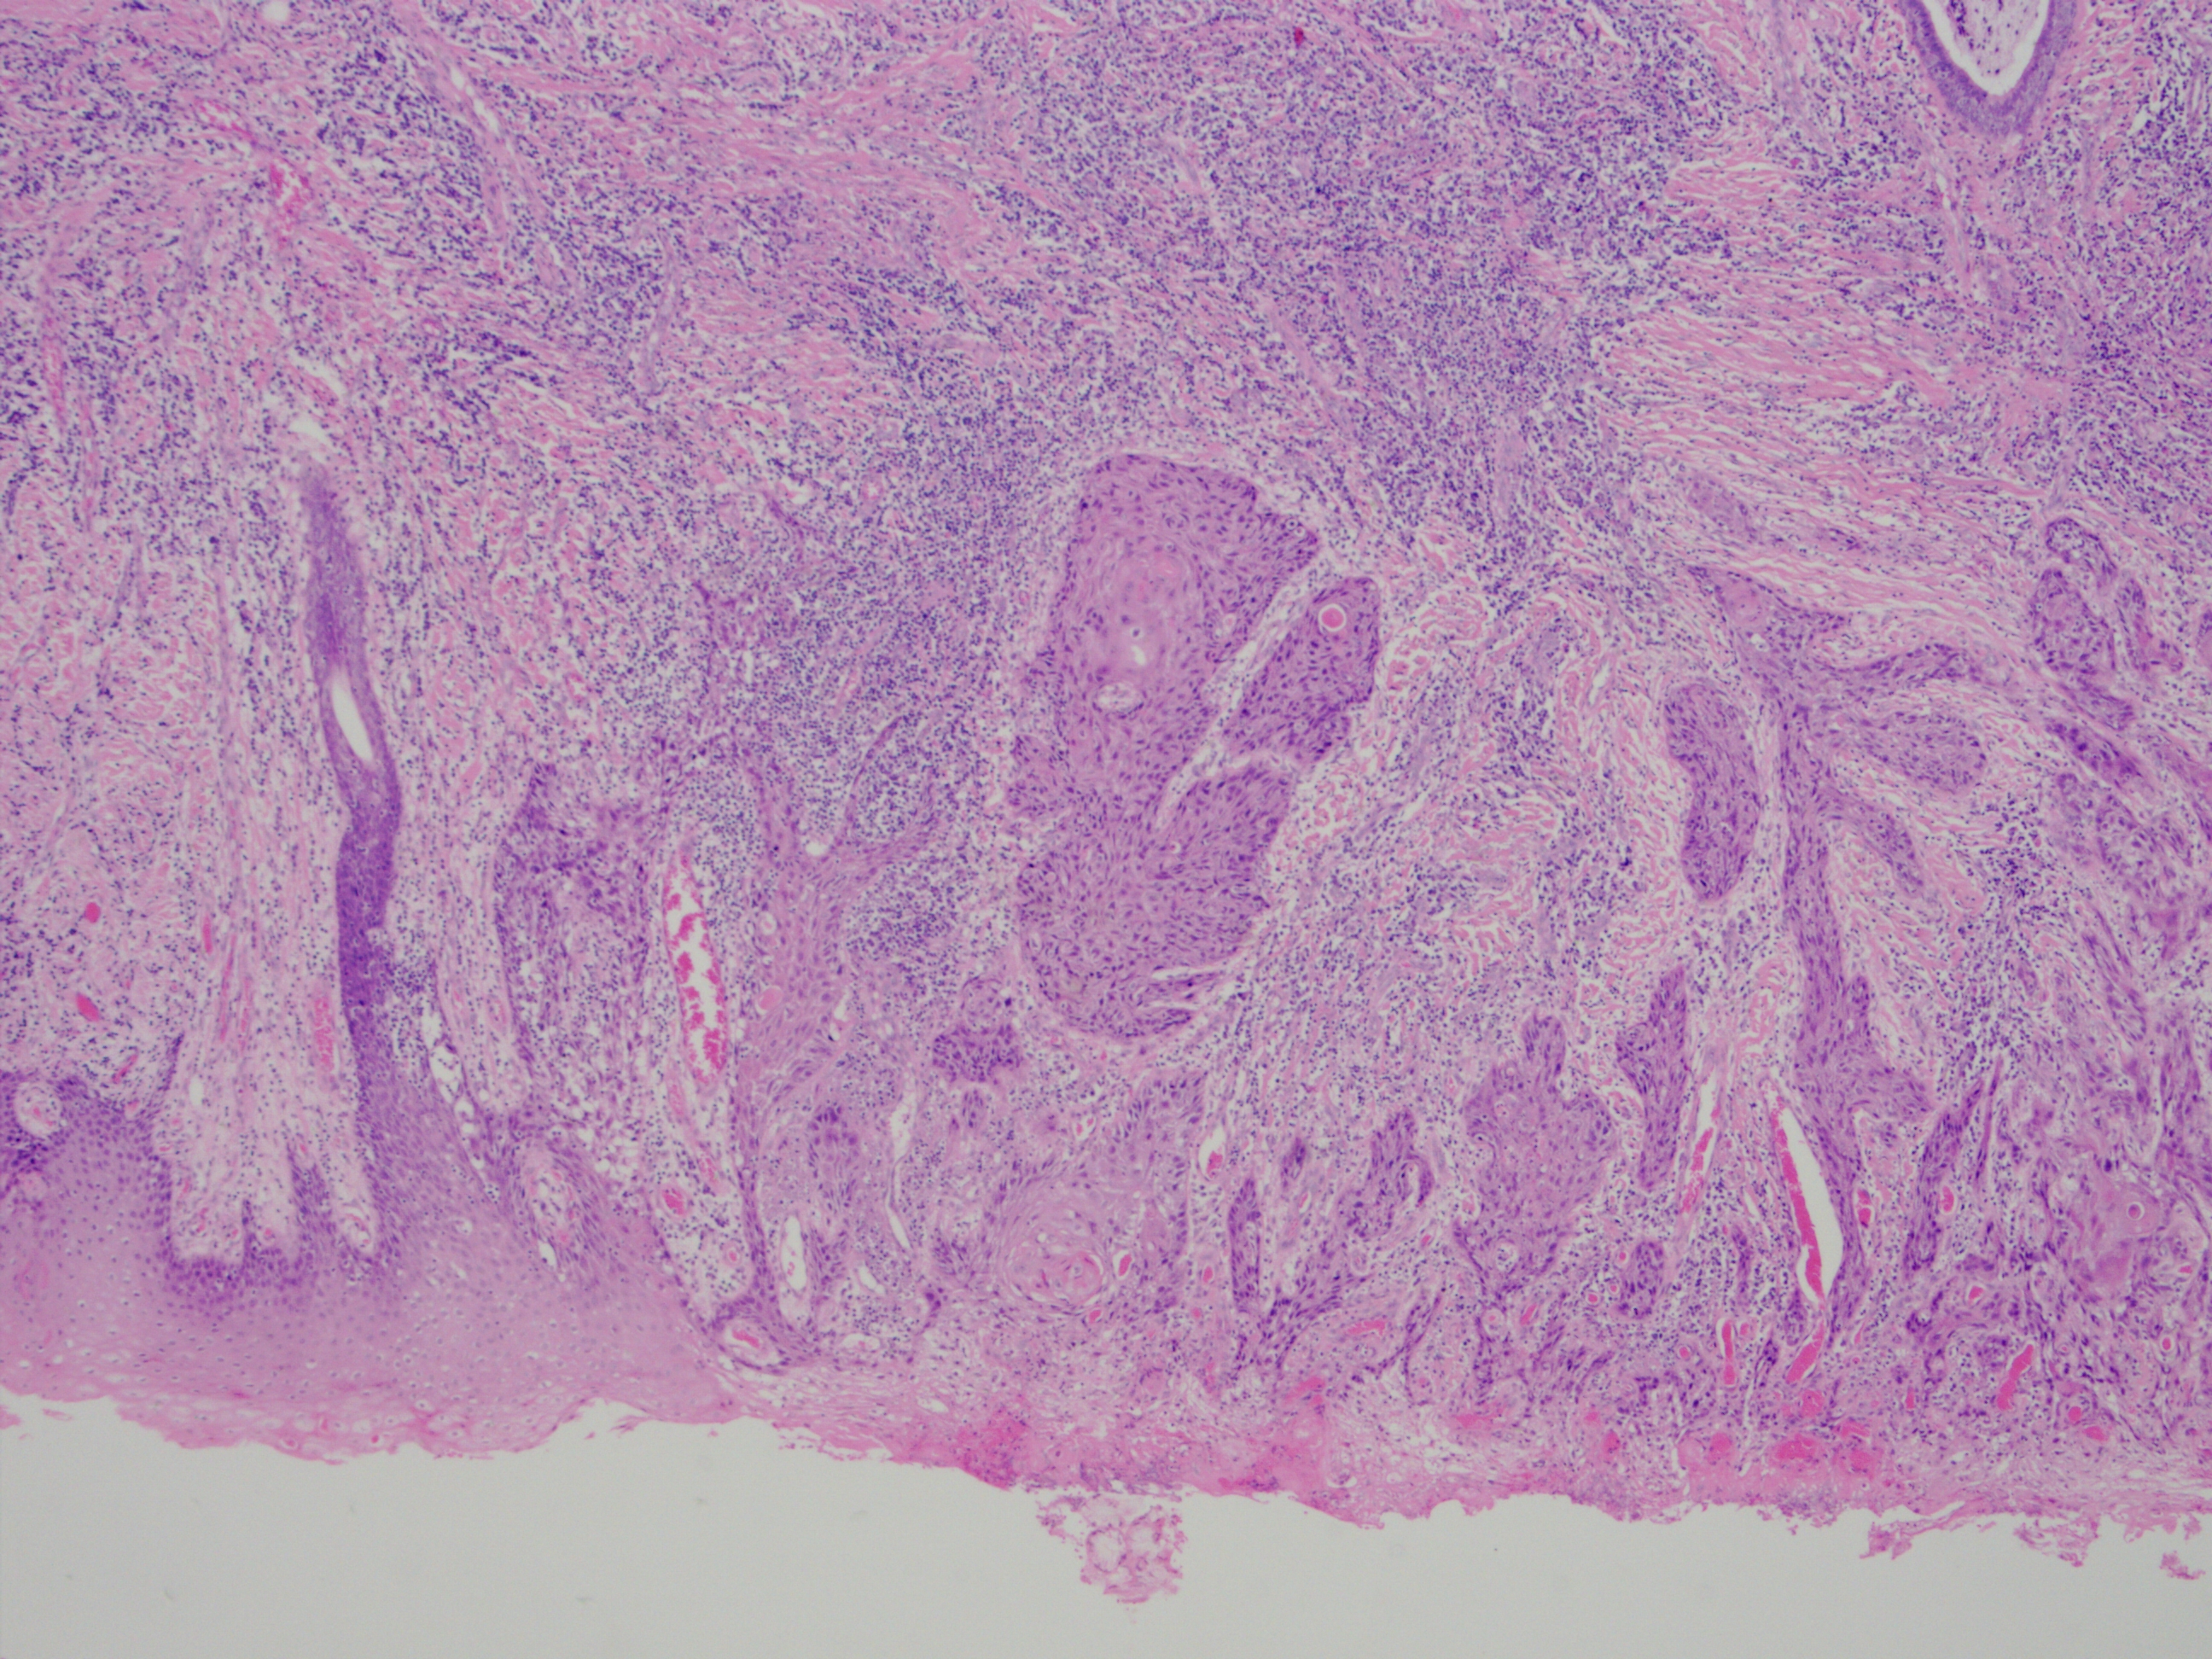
Figure 1. H&E, 4x objective.
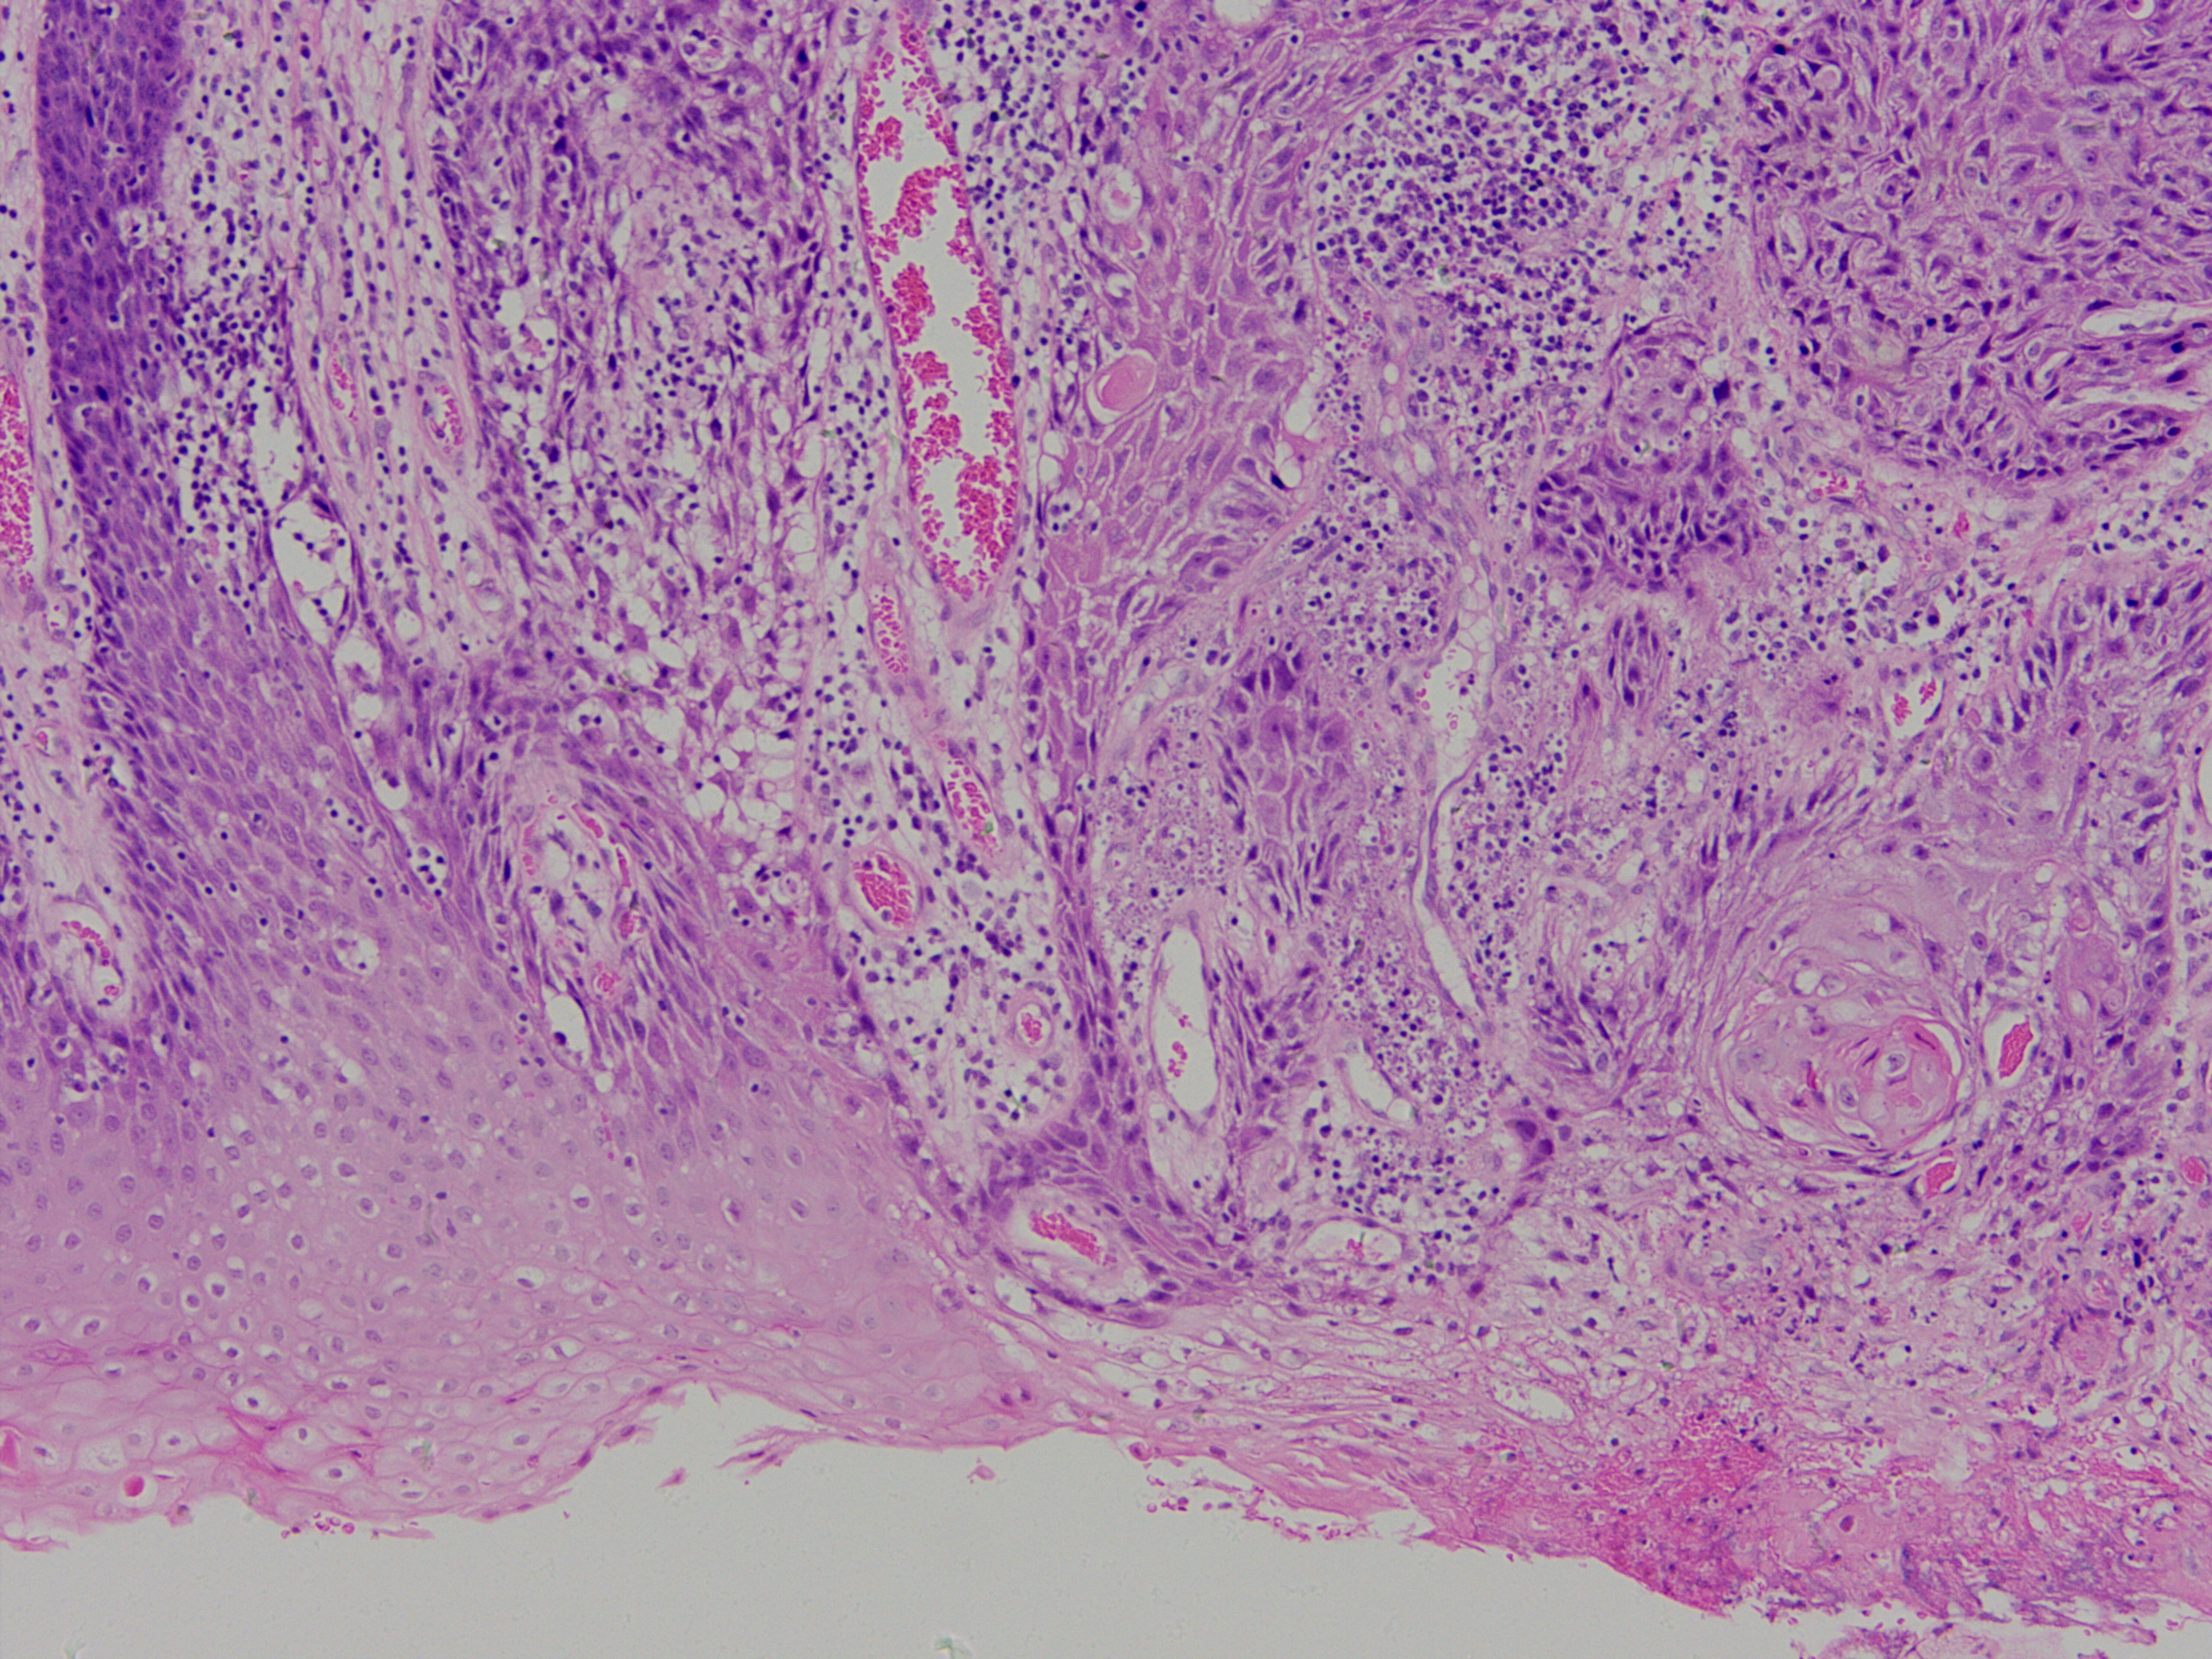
Figure 2. H&E, 10x objective.
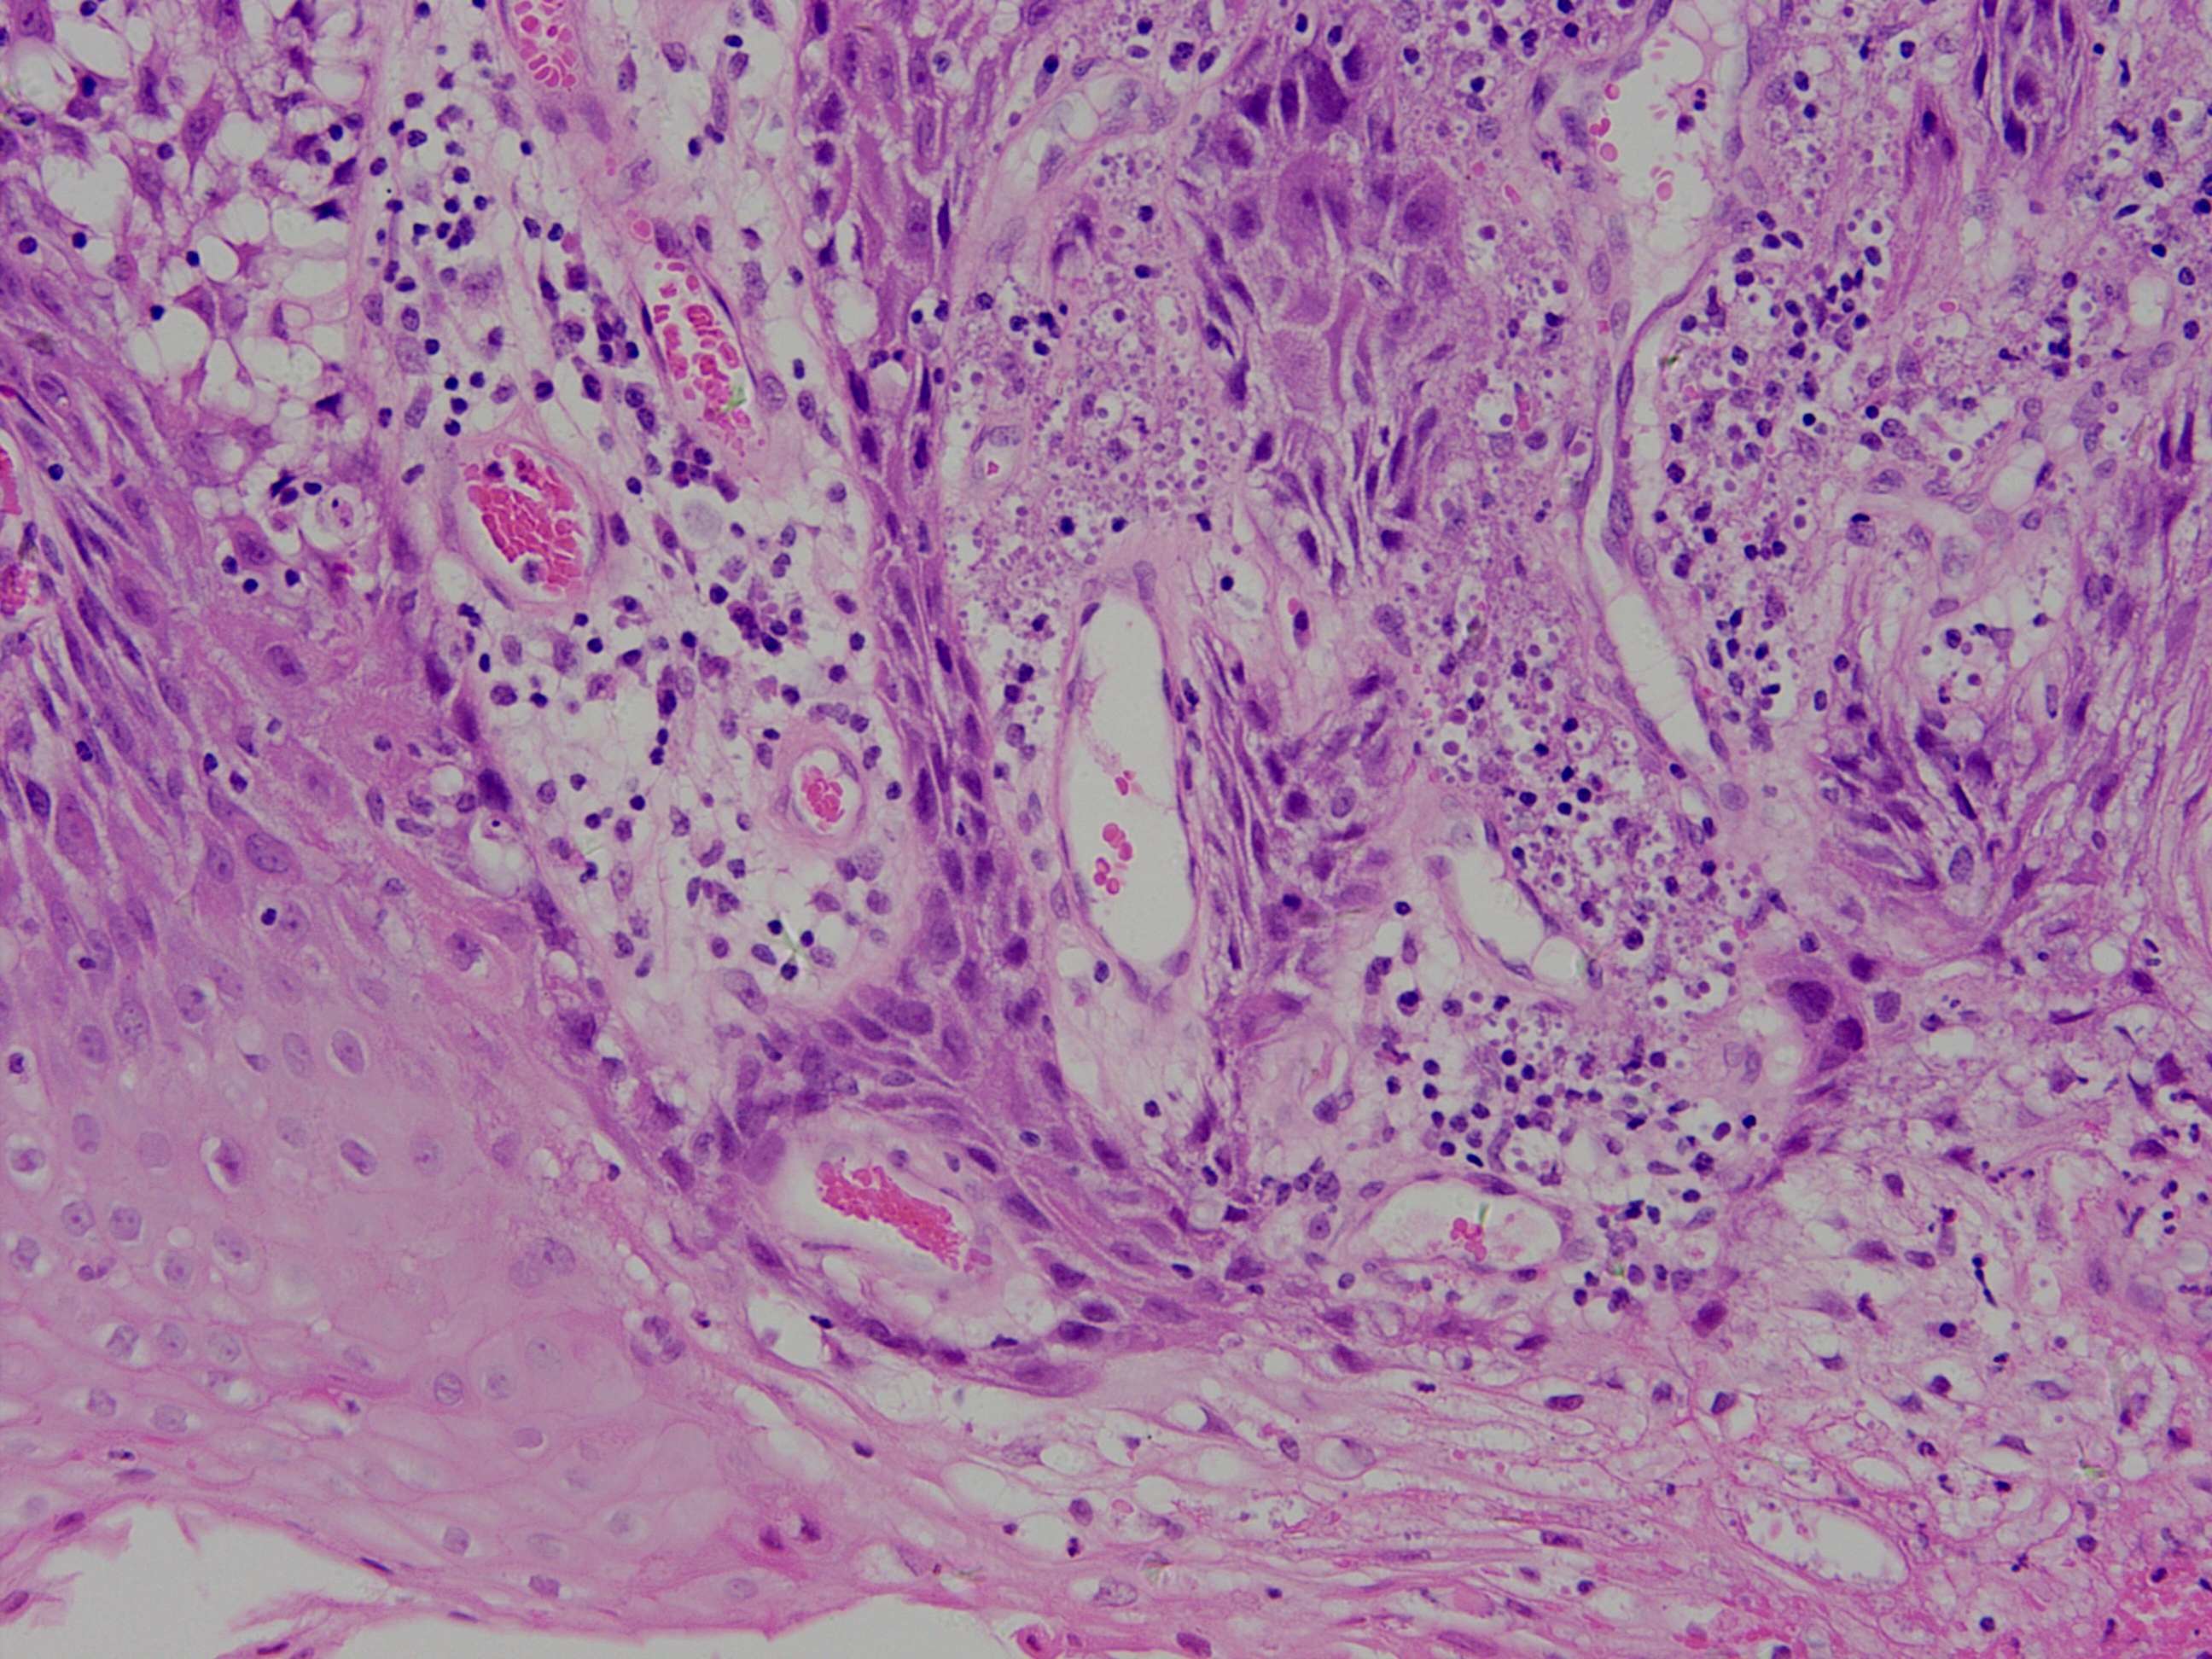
Figure 3. H&E, 20x objective.
Hematoxylin and eosin section from the oropharynx or palate, with the lesion photographed through the microscope.
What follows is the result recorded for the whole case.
Pathology gave a diagnosis of squamous cell carcinoma, well differentiated.